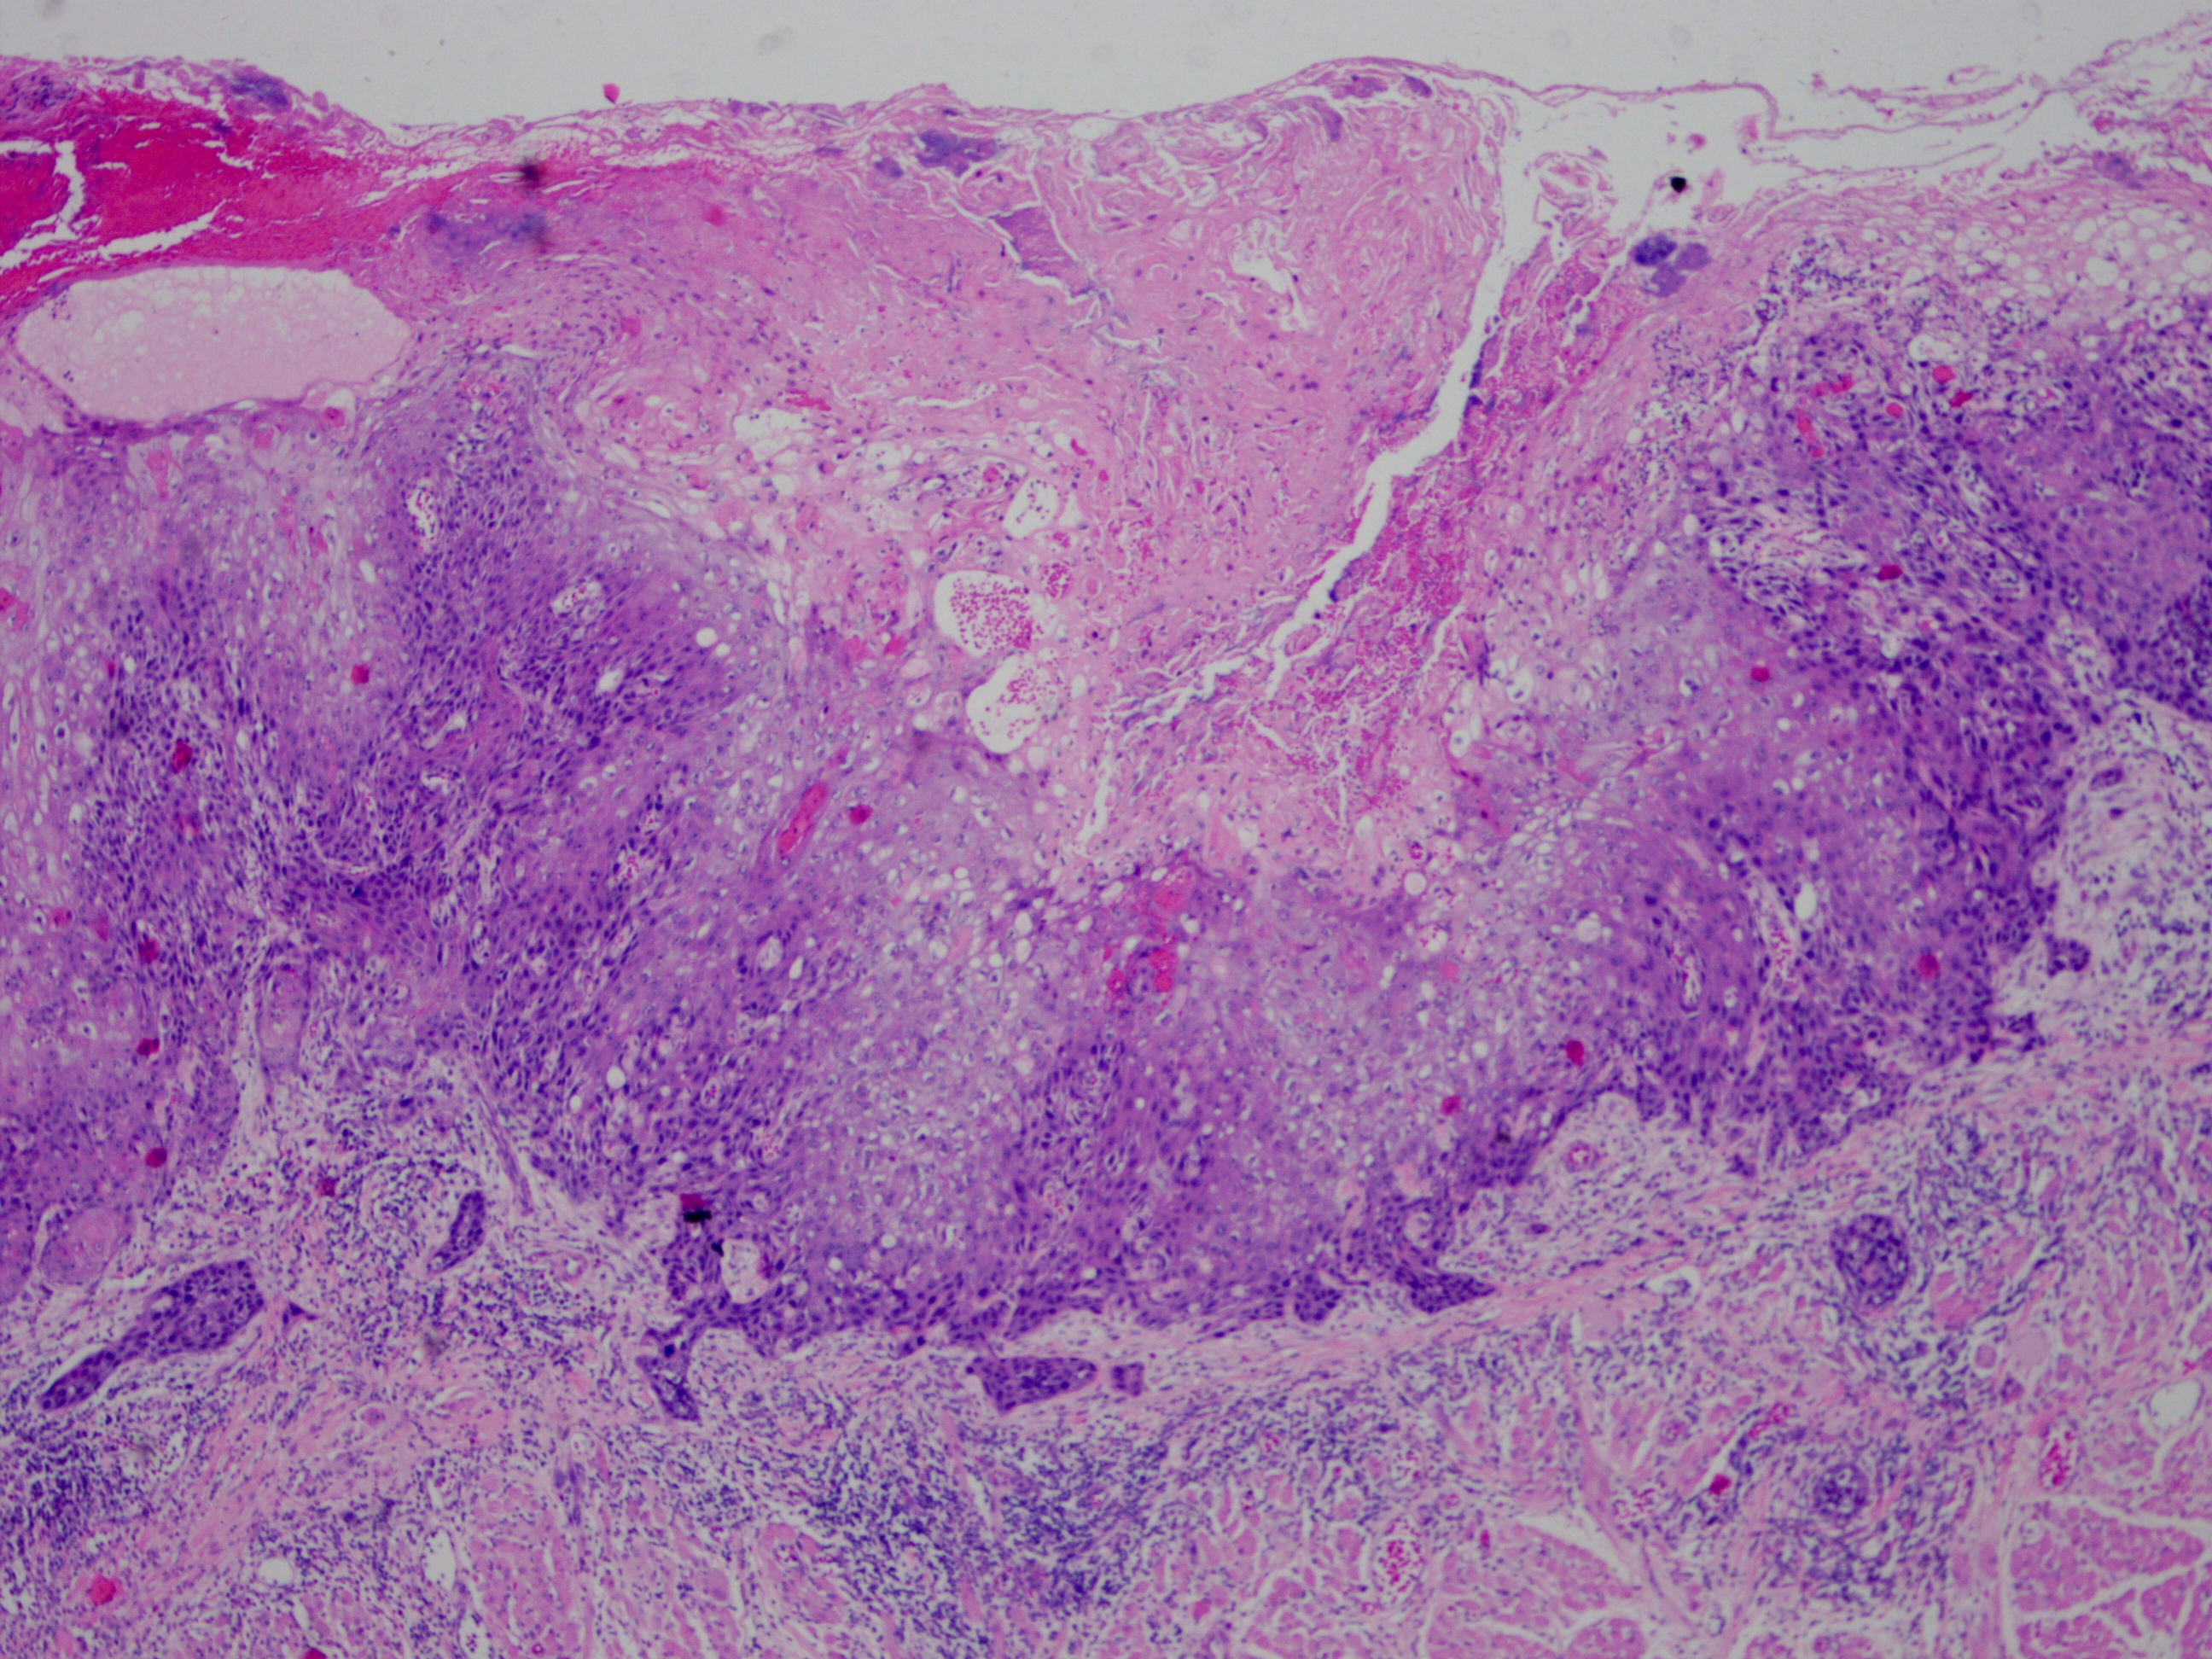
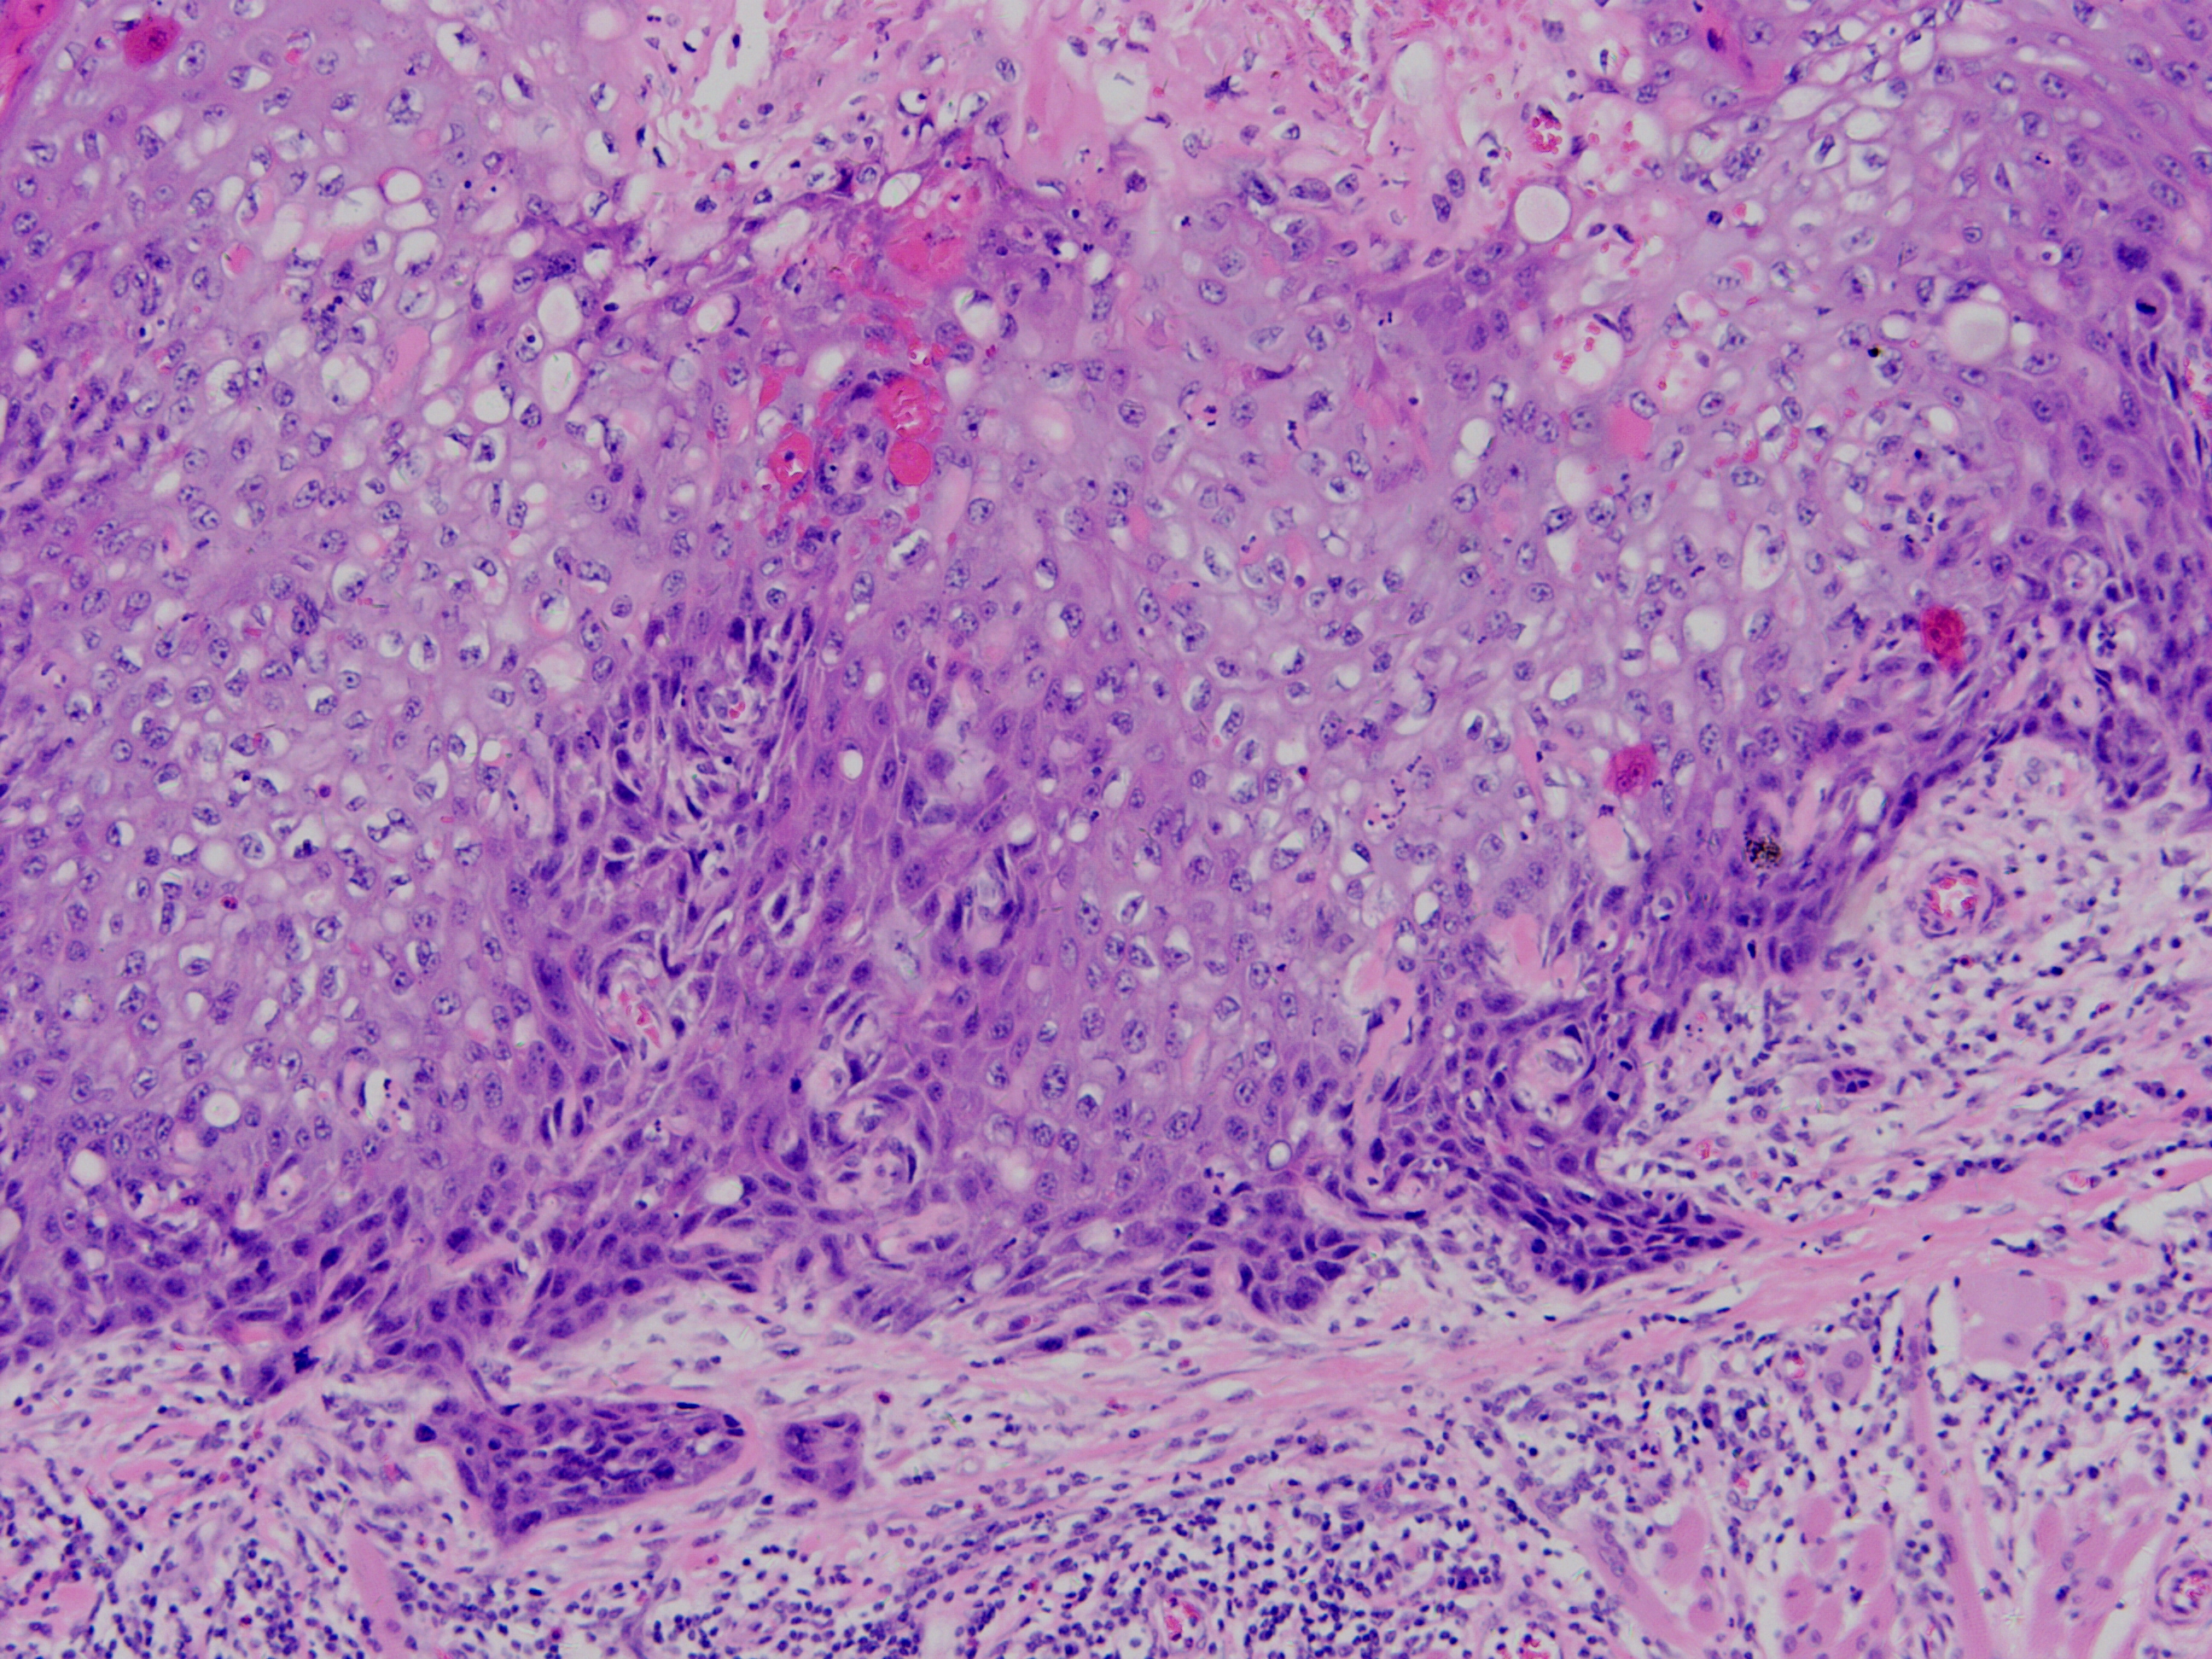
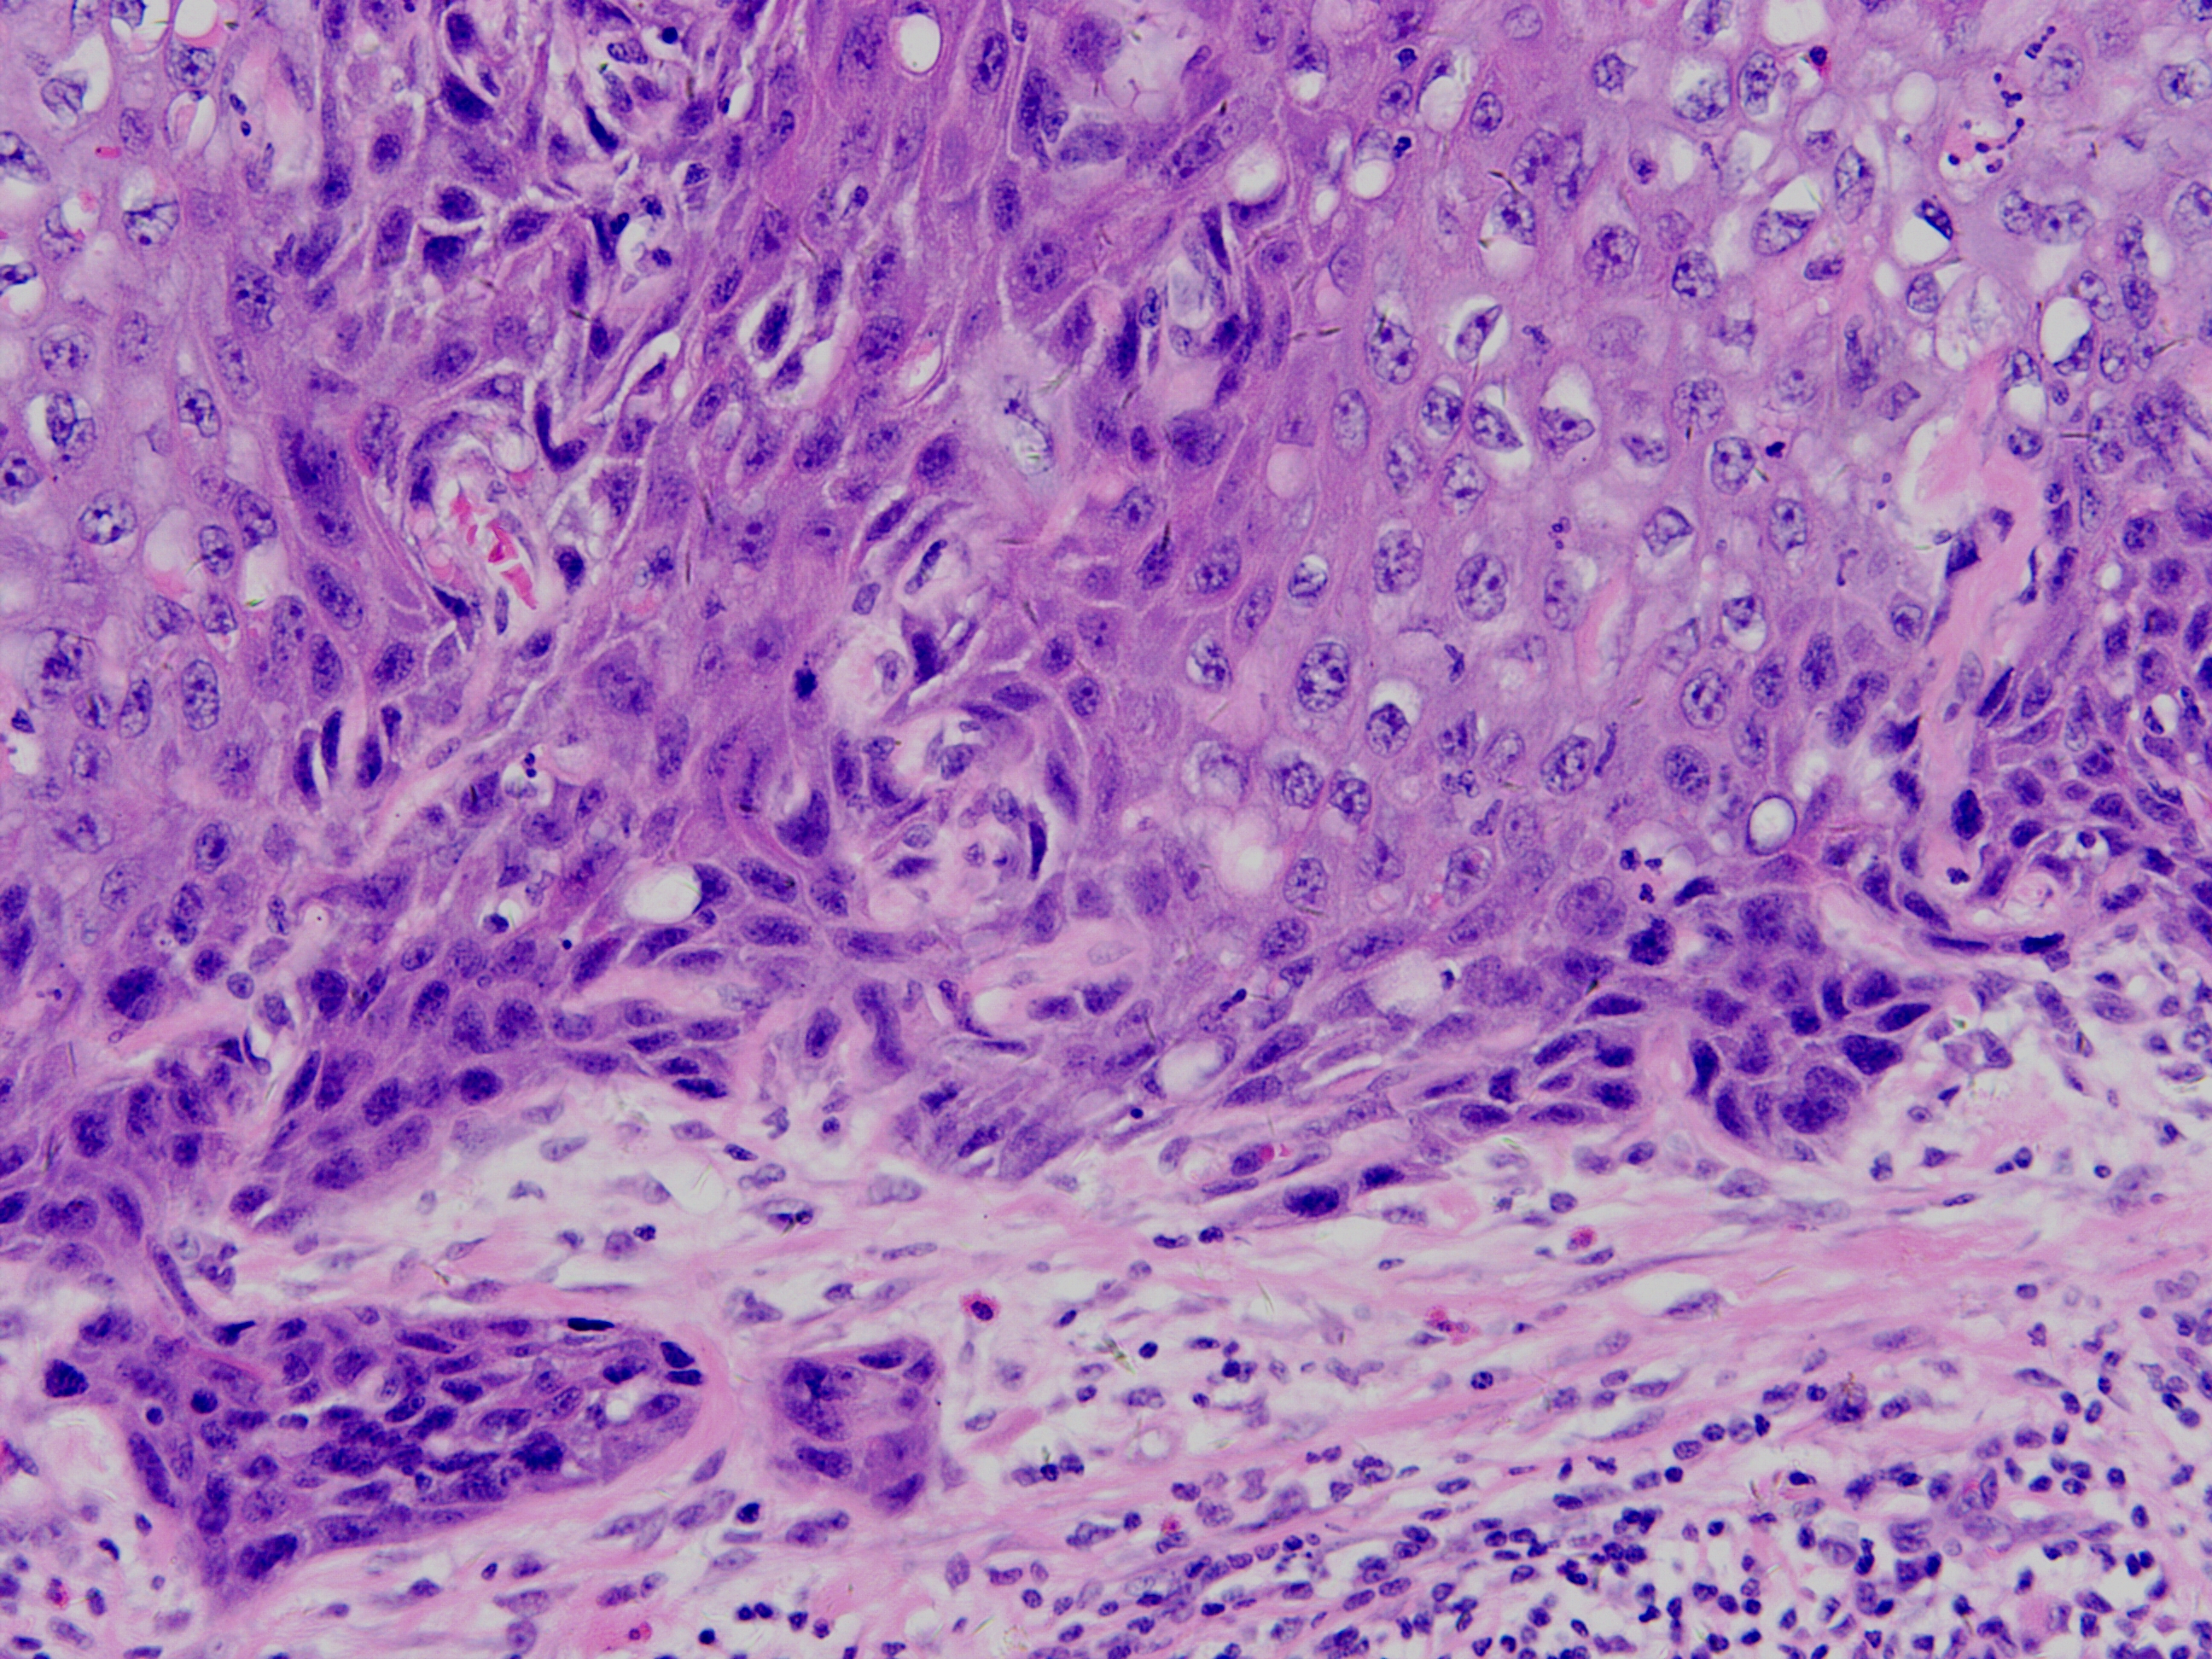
Light microscopy, hematoxylin and eosin stain, tissue from the tongue. In view is the central part of the tumor at ×40, ×100 and ×200, in that order.
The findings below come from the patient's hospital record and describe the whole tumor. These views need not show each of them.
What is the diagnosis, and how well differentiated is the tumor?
Well differentiated squamous cell carcinoma (G1).
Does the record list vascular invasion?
No.
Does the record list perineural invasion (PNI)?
No, none was recorded.
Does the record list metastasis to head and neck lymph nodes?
Yes.
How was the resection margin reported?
Negative.